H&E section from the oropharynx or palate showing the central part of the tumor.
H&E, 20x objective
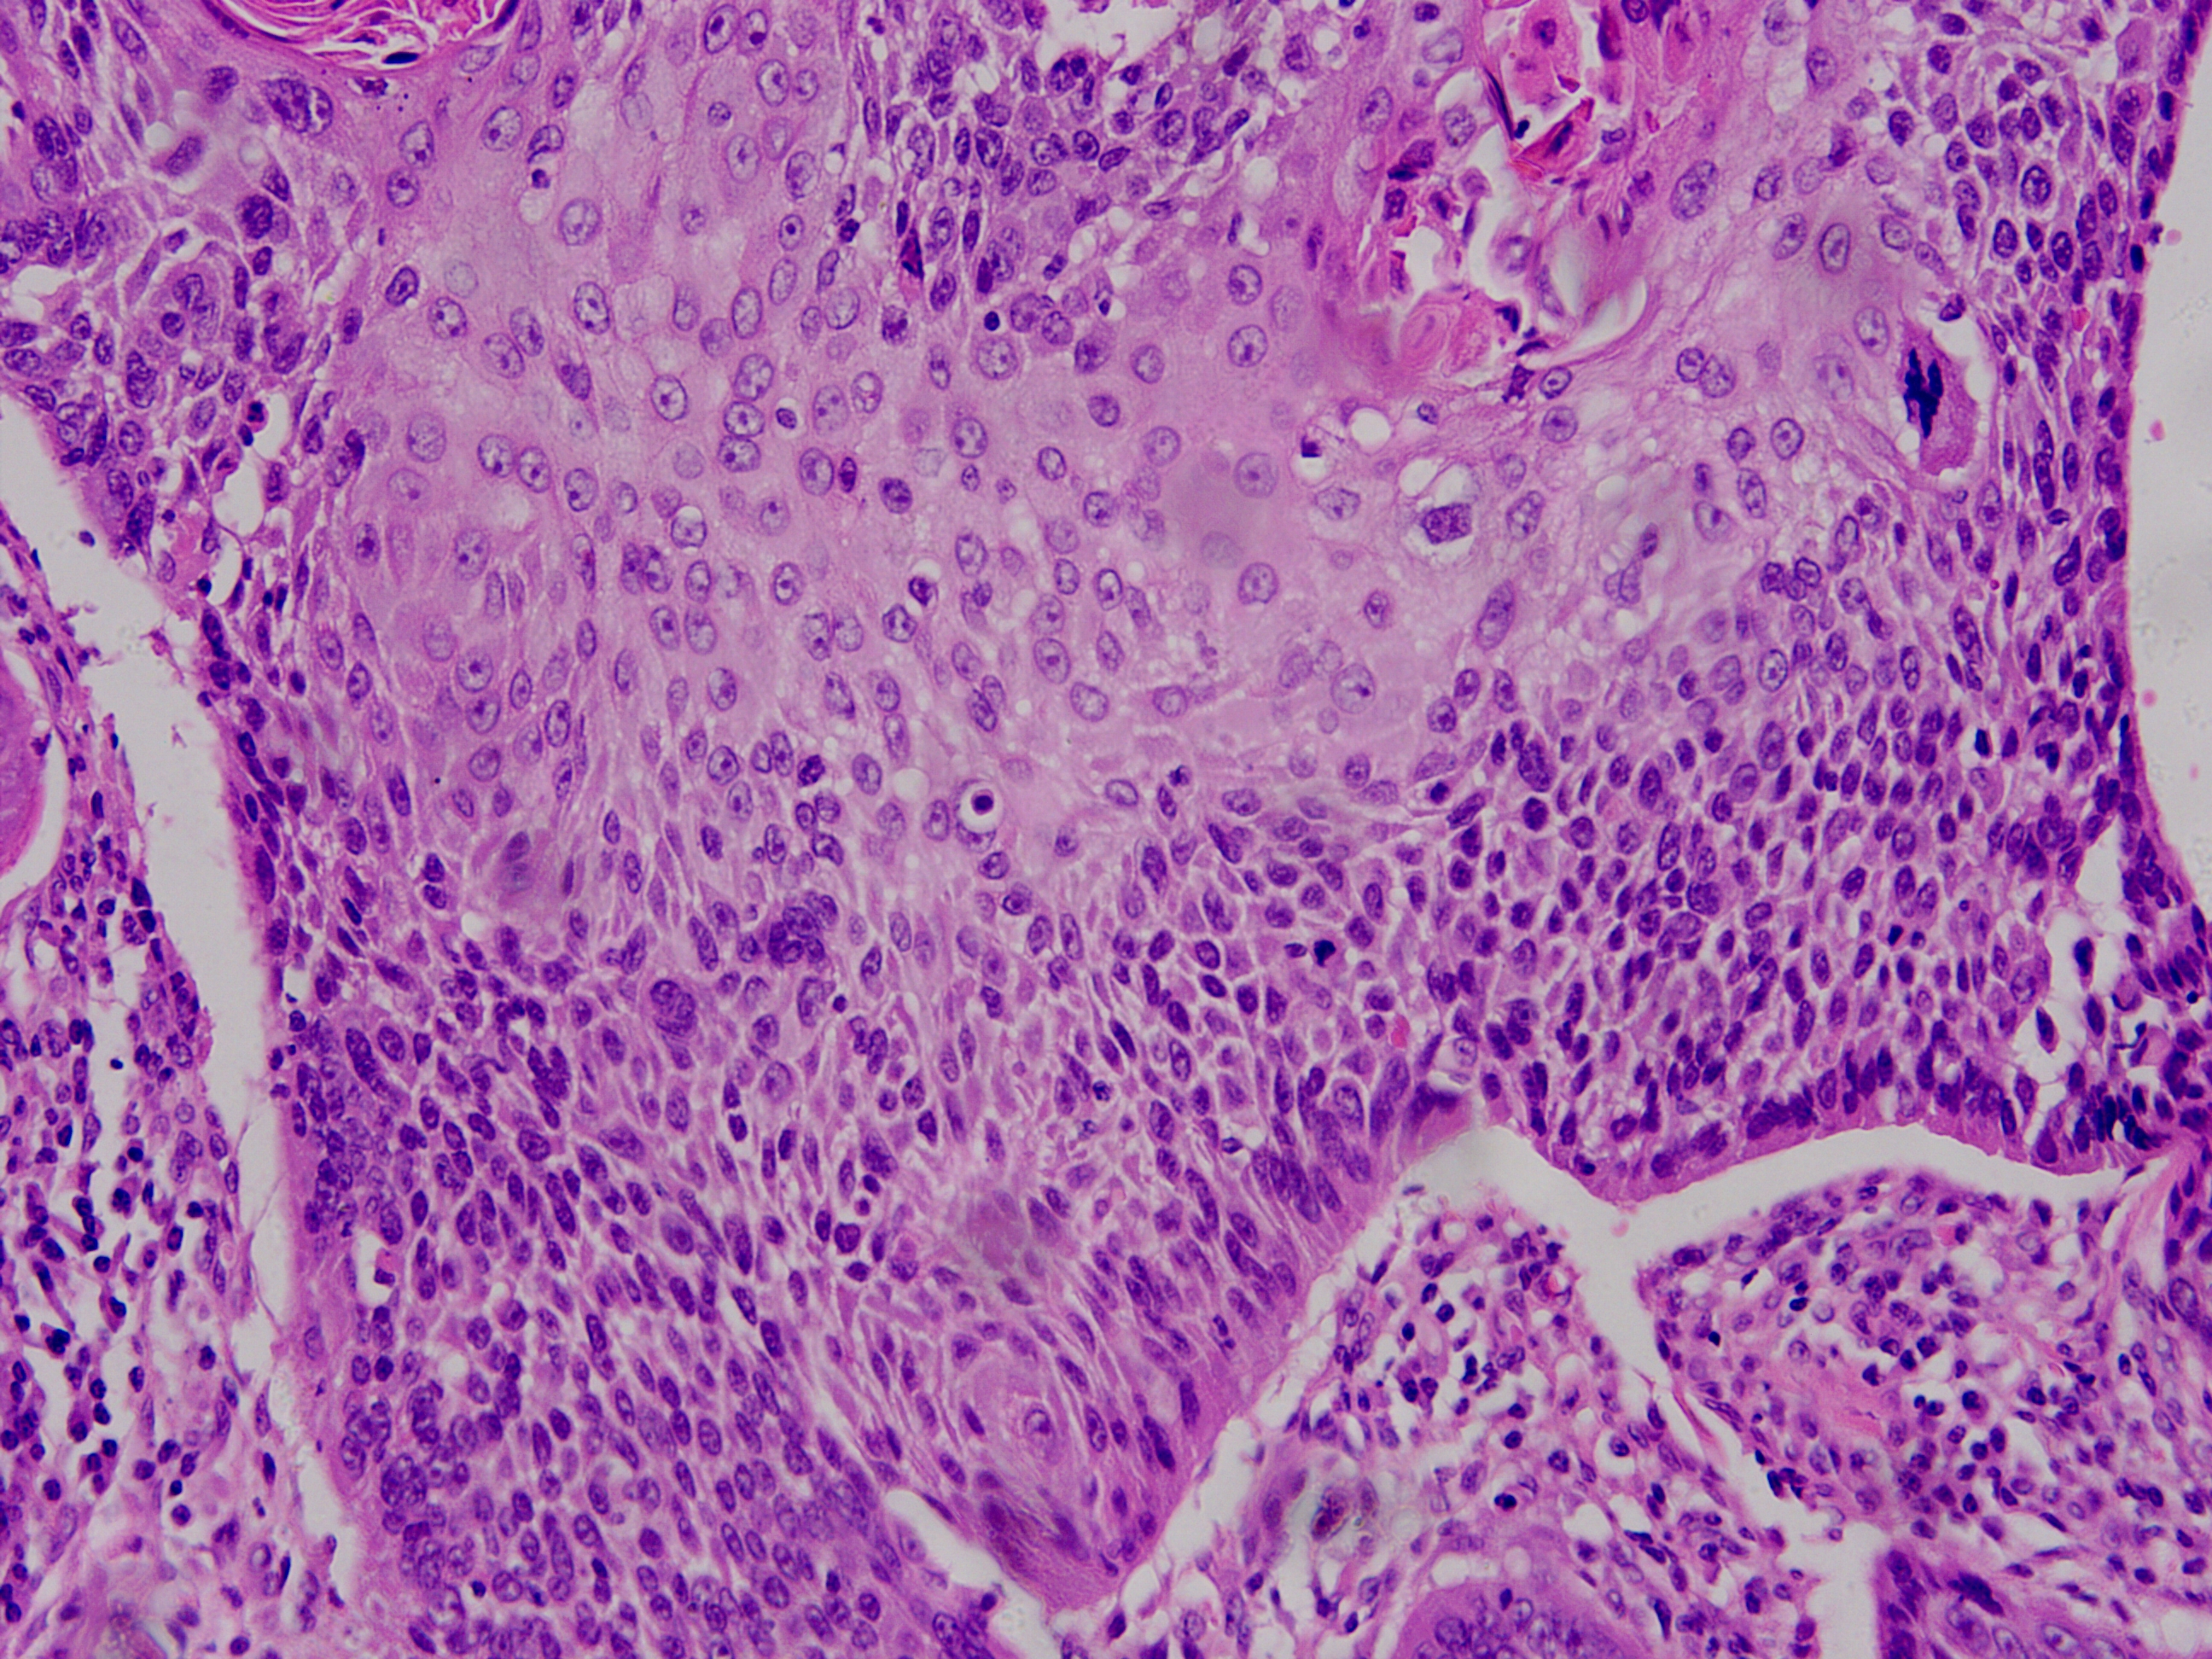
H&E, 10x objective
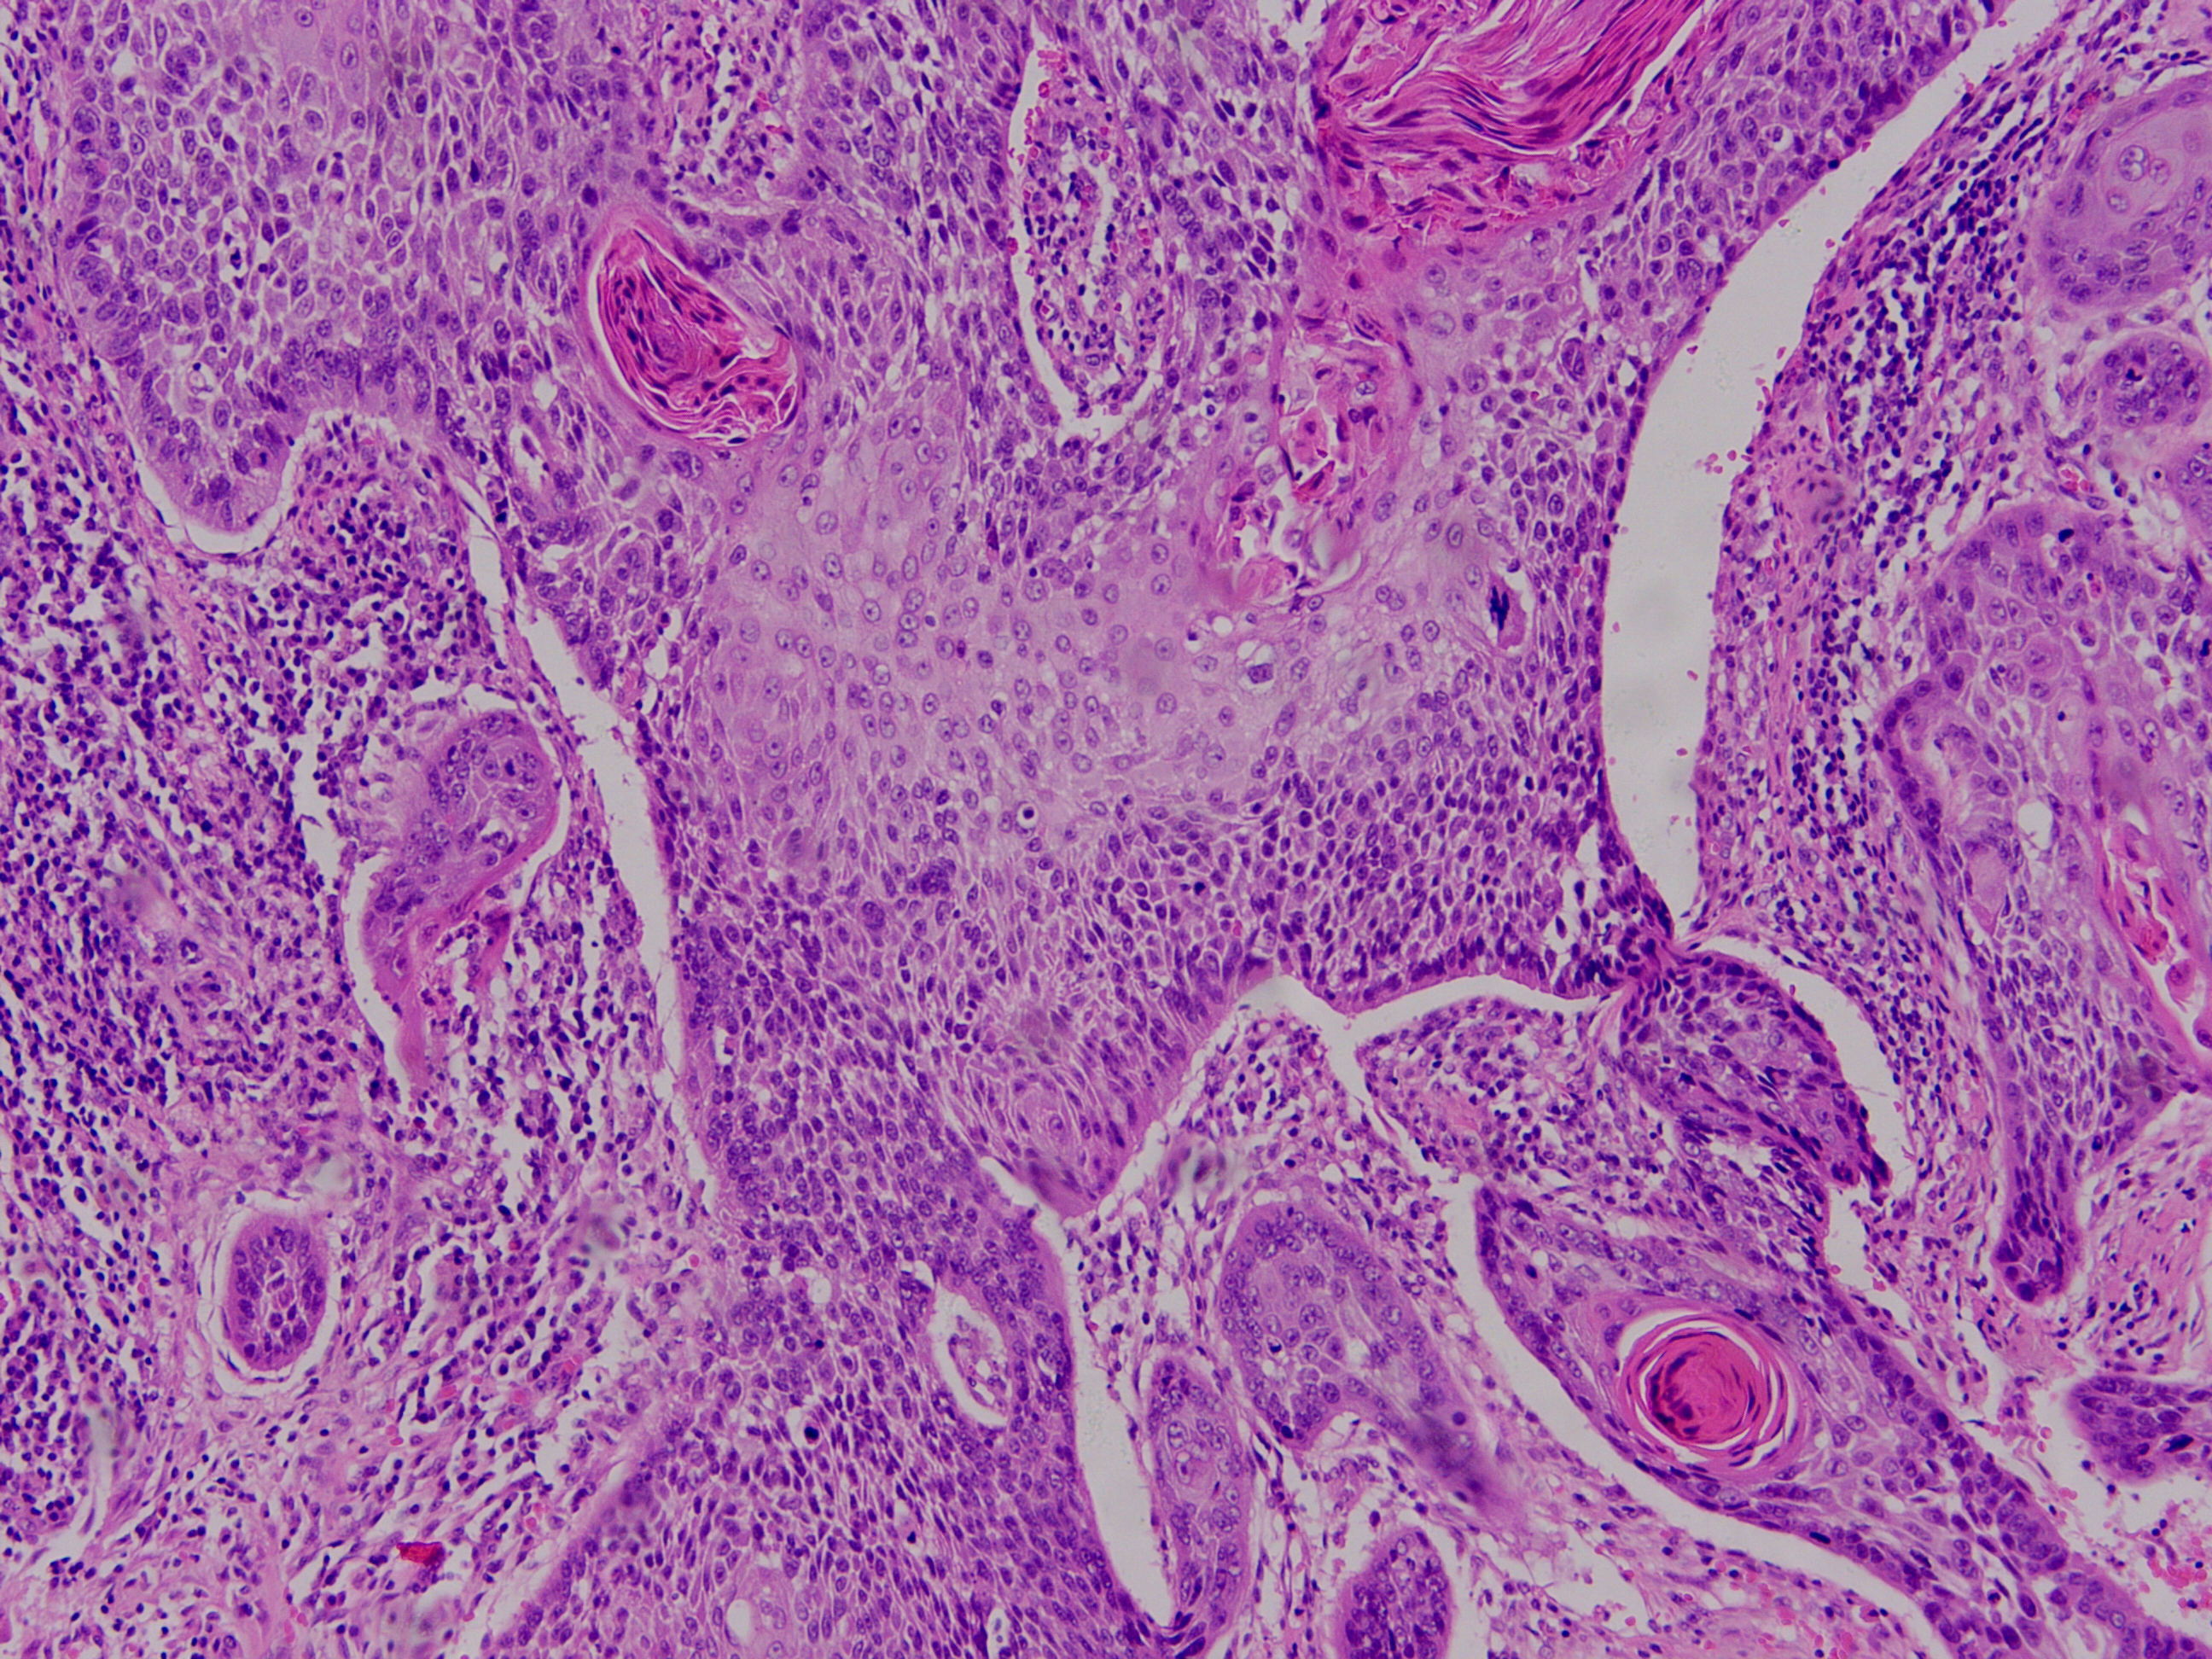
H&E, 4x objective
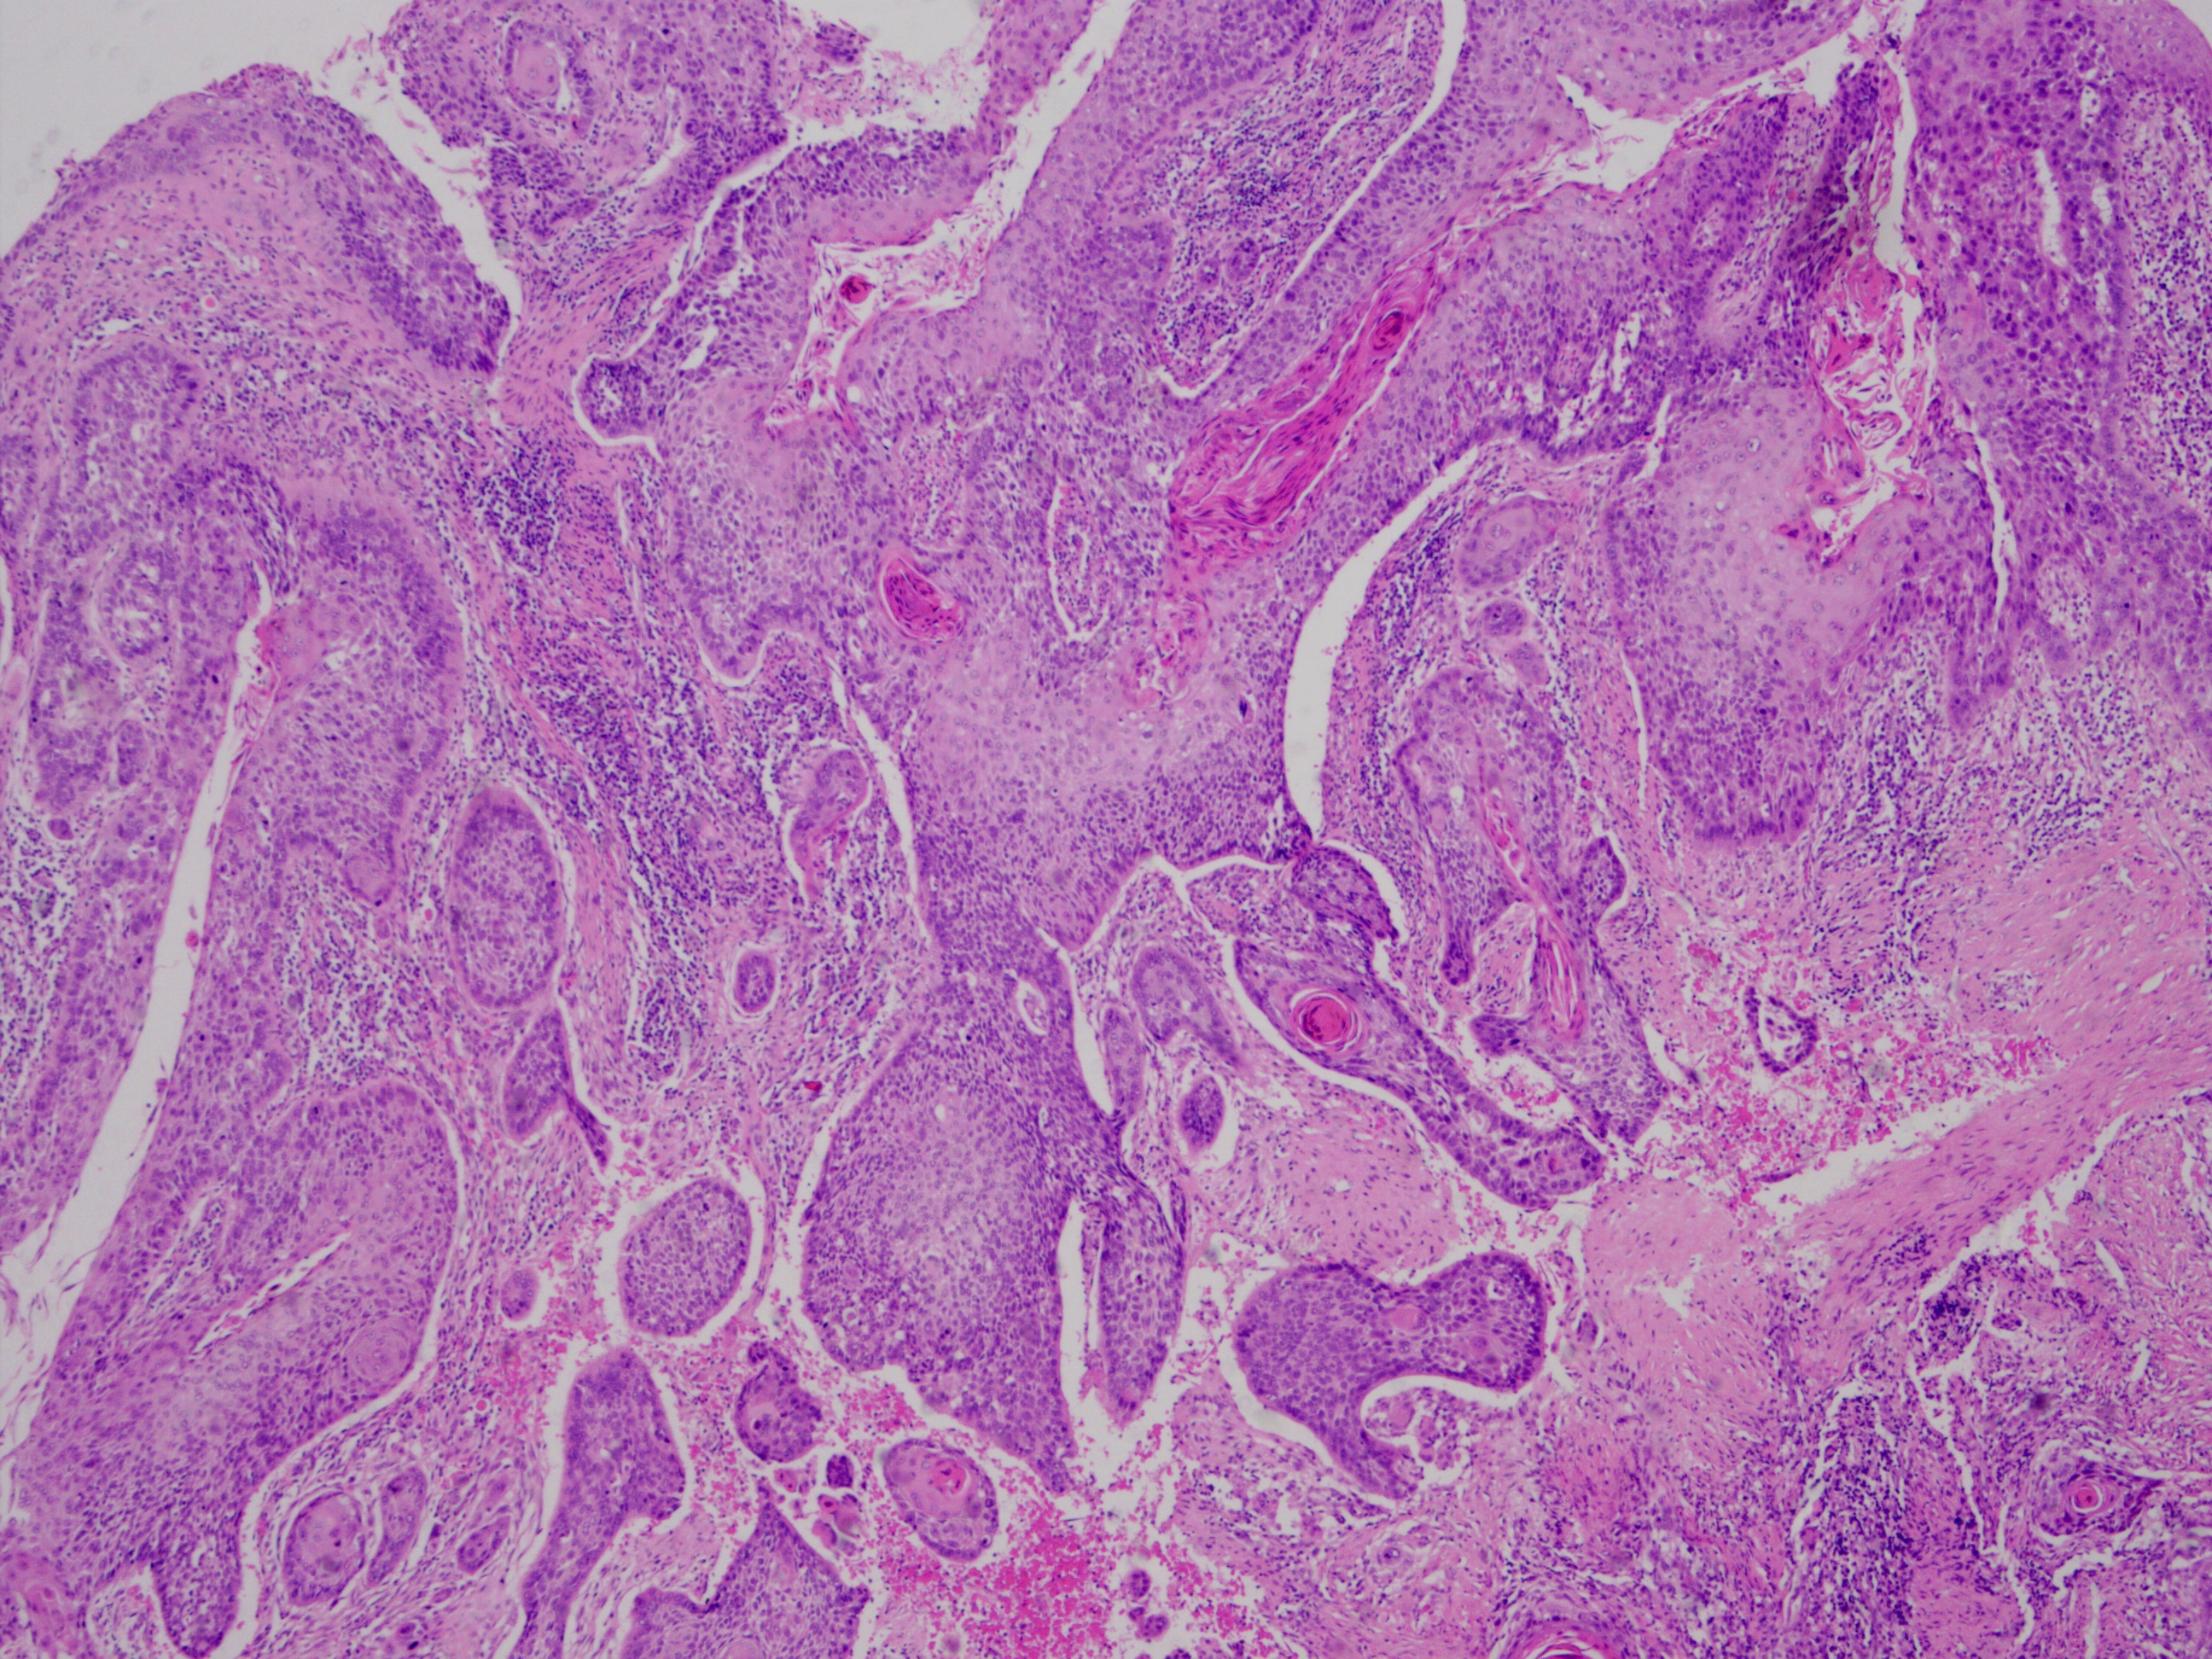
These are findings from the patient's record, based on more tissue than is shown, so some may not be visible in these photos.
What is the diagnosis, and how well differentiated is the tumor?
Squamous cell carcinoma, well differentiated.
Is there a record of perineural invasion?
No, none was recorded.
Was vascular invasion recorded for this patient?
No, none was recorded.
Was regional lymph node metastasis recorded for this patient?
No, none was recorded.
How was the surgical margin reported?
Negative.